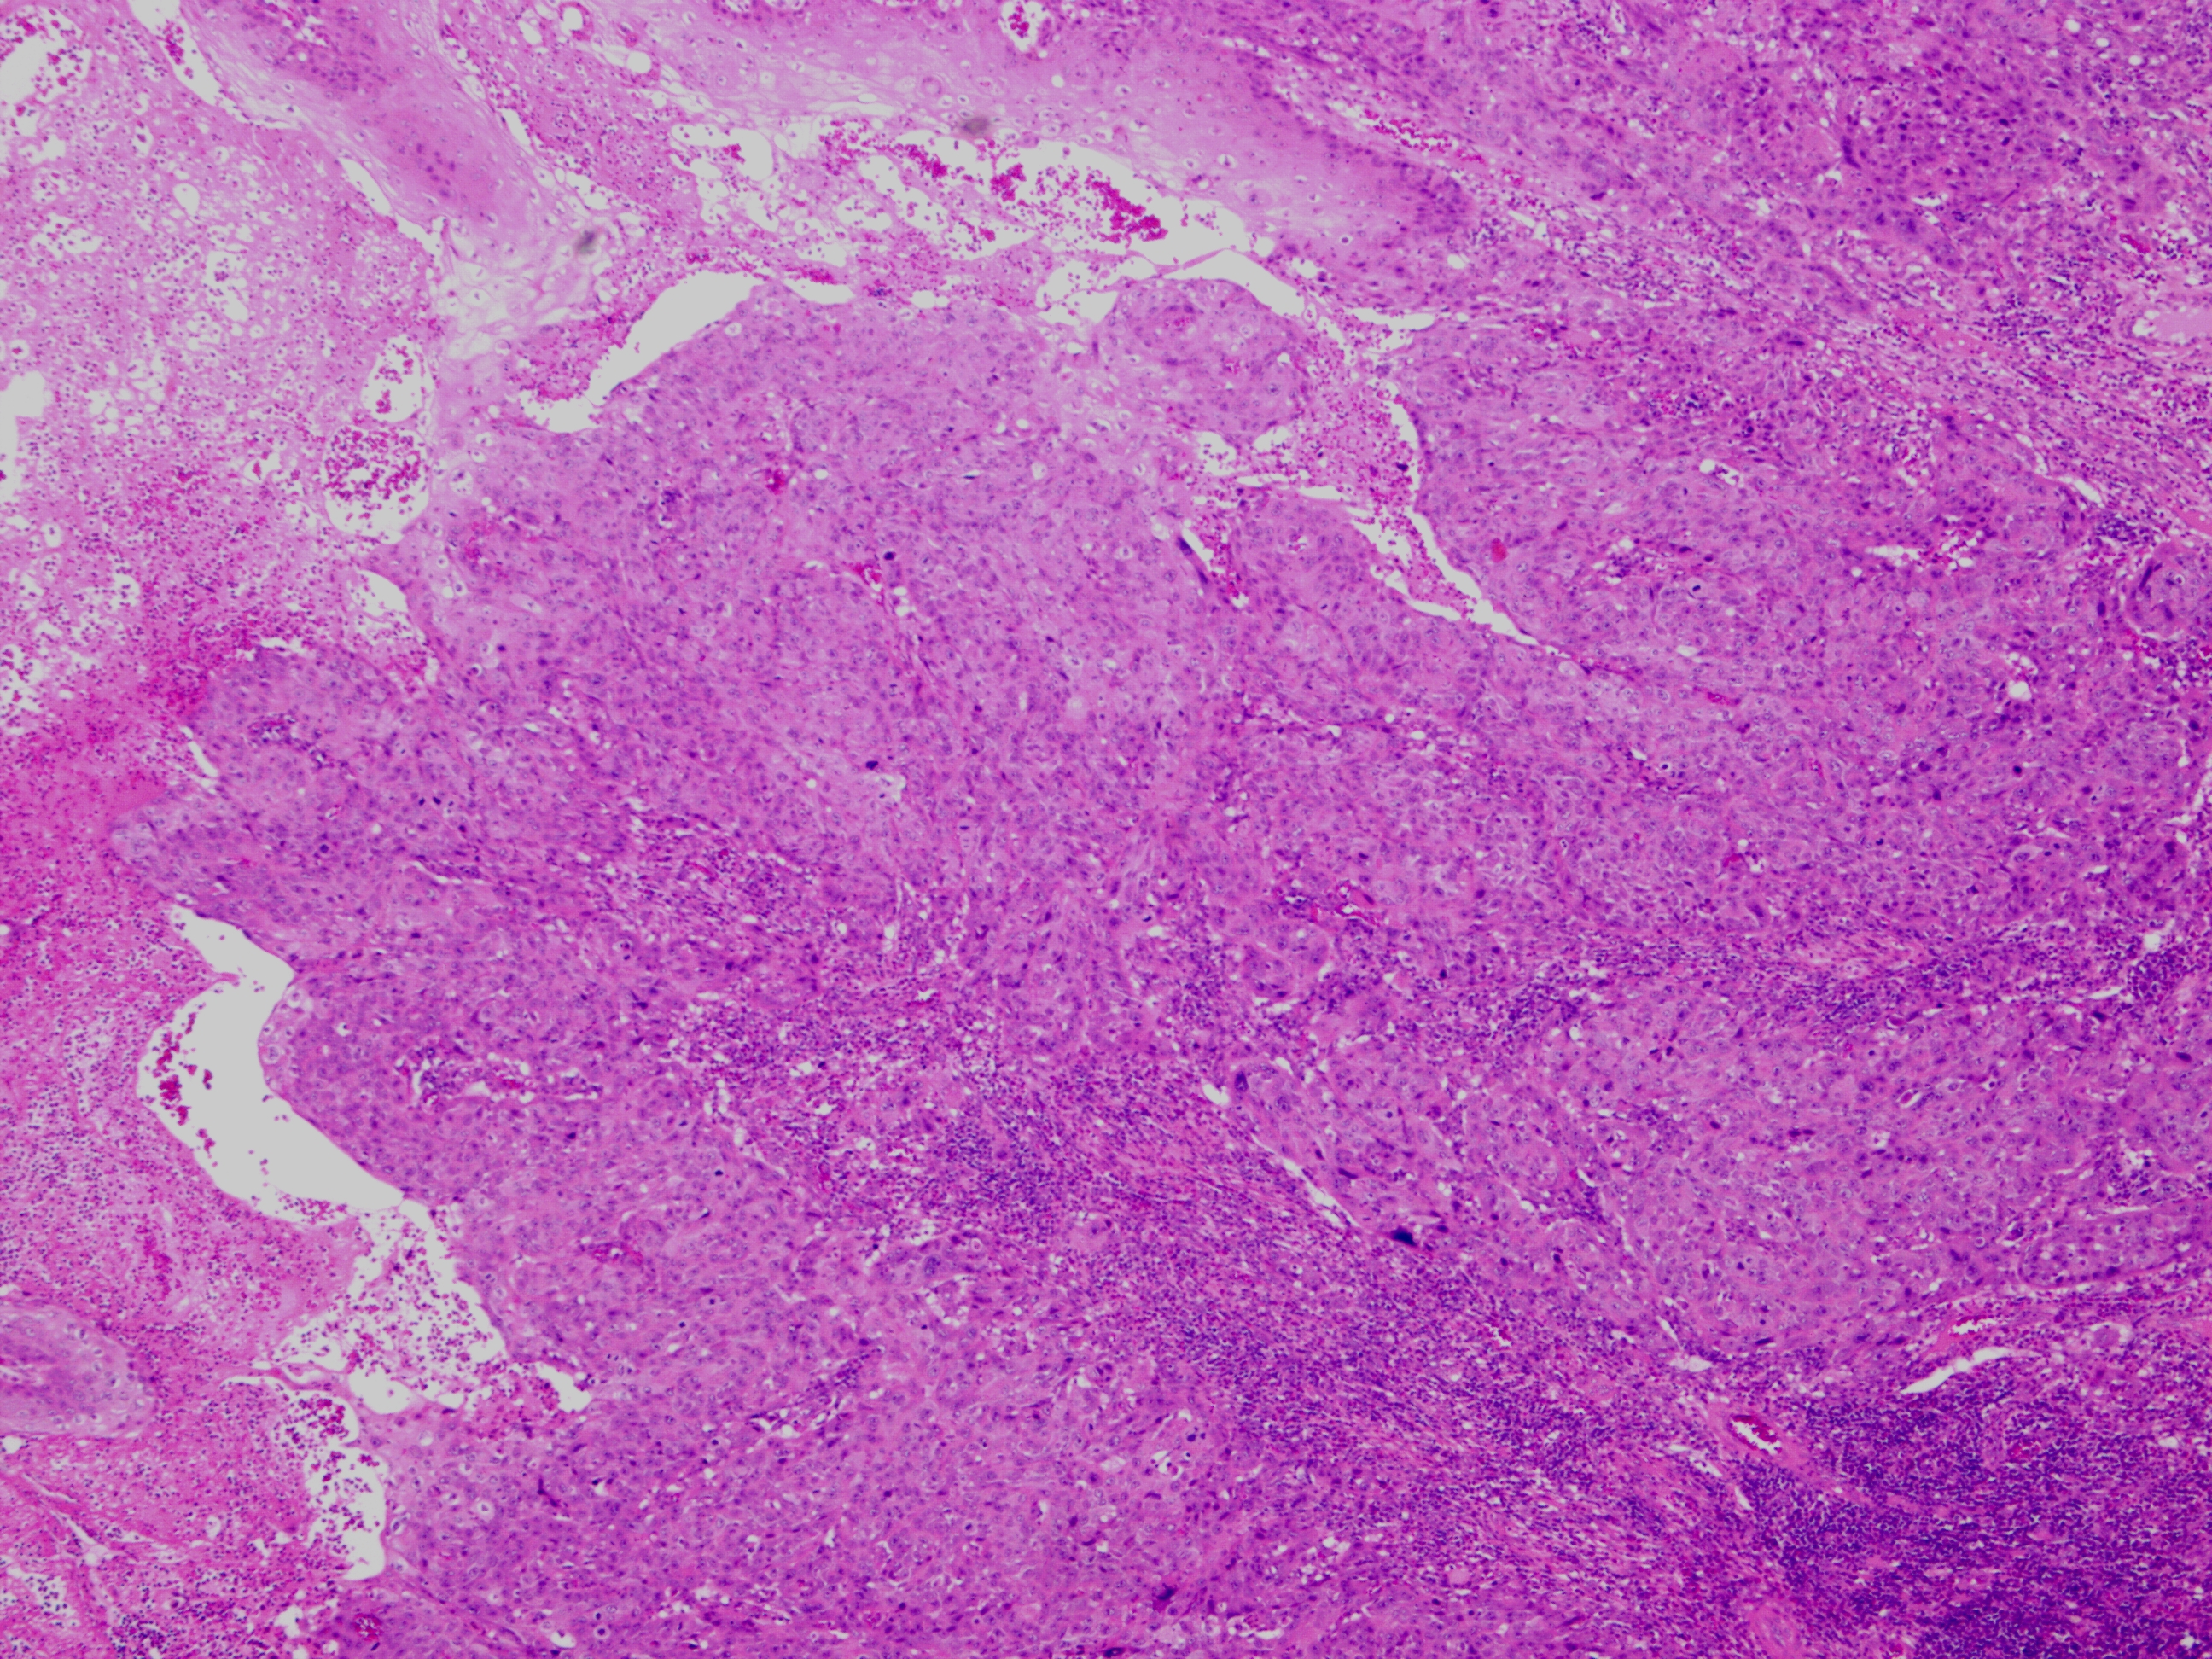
(H&E, original magnification ×40)
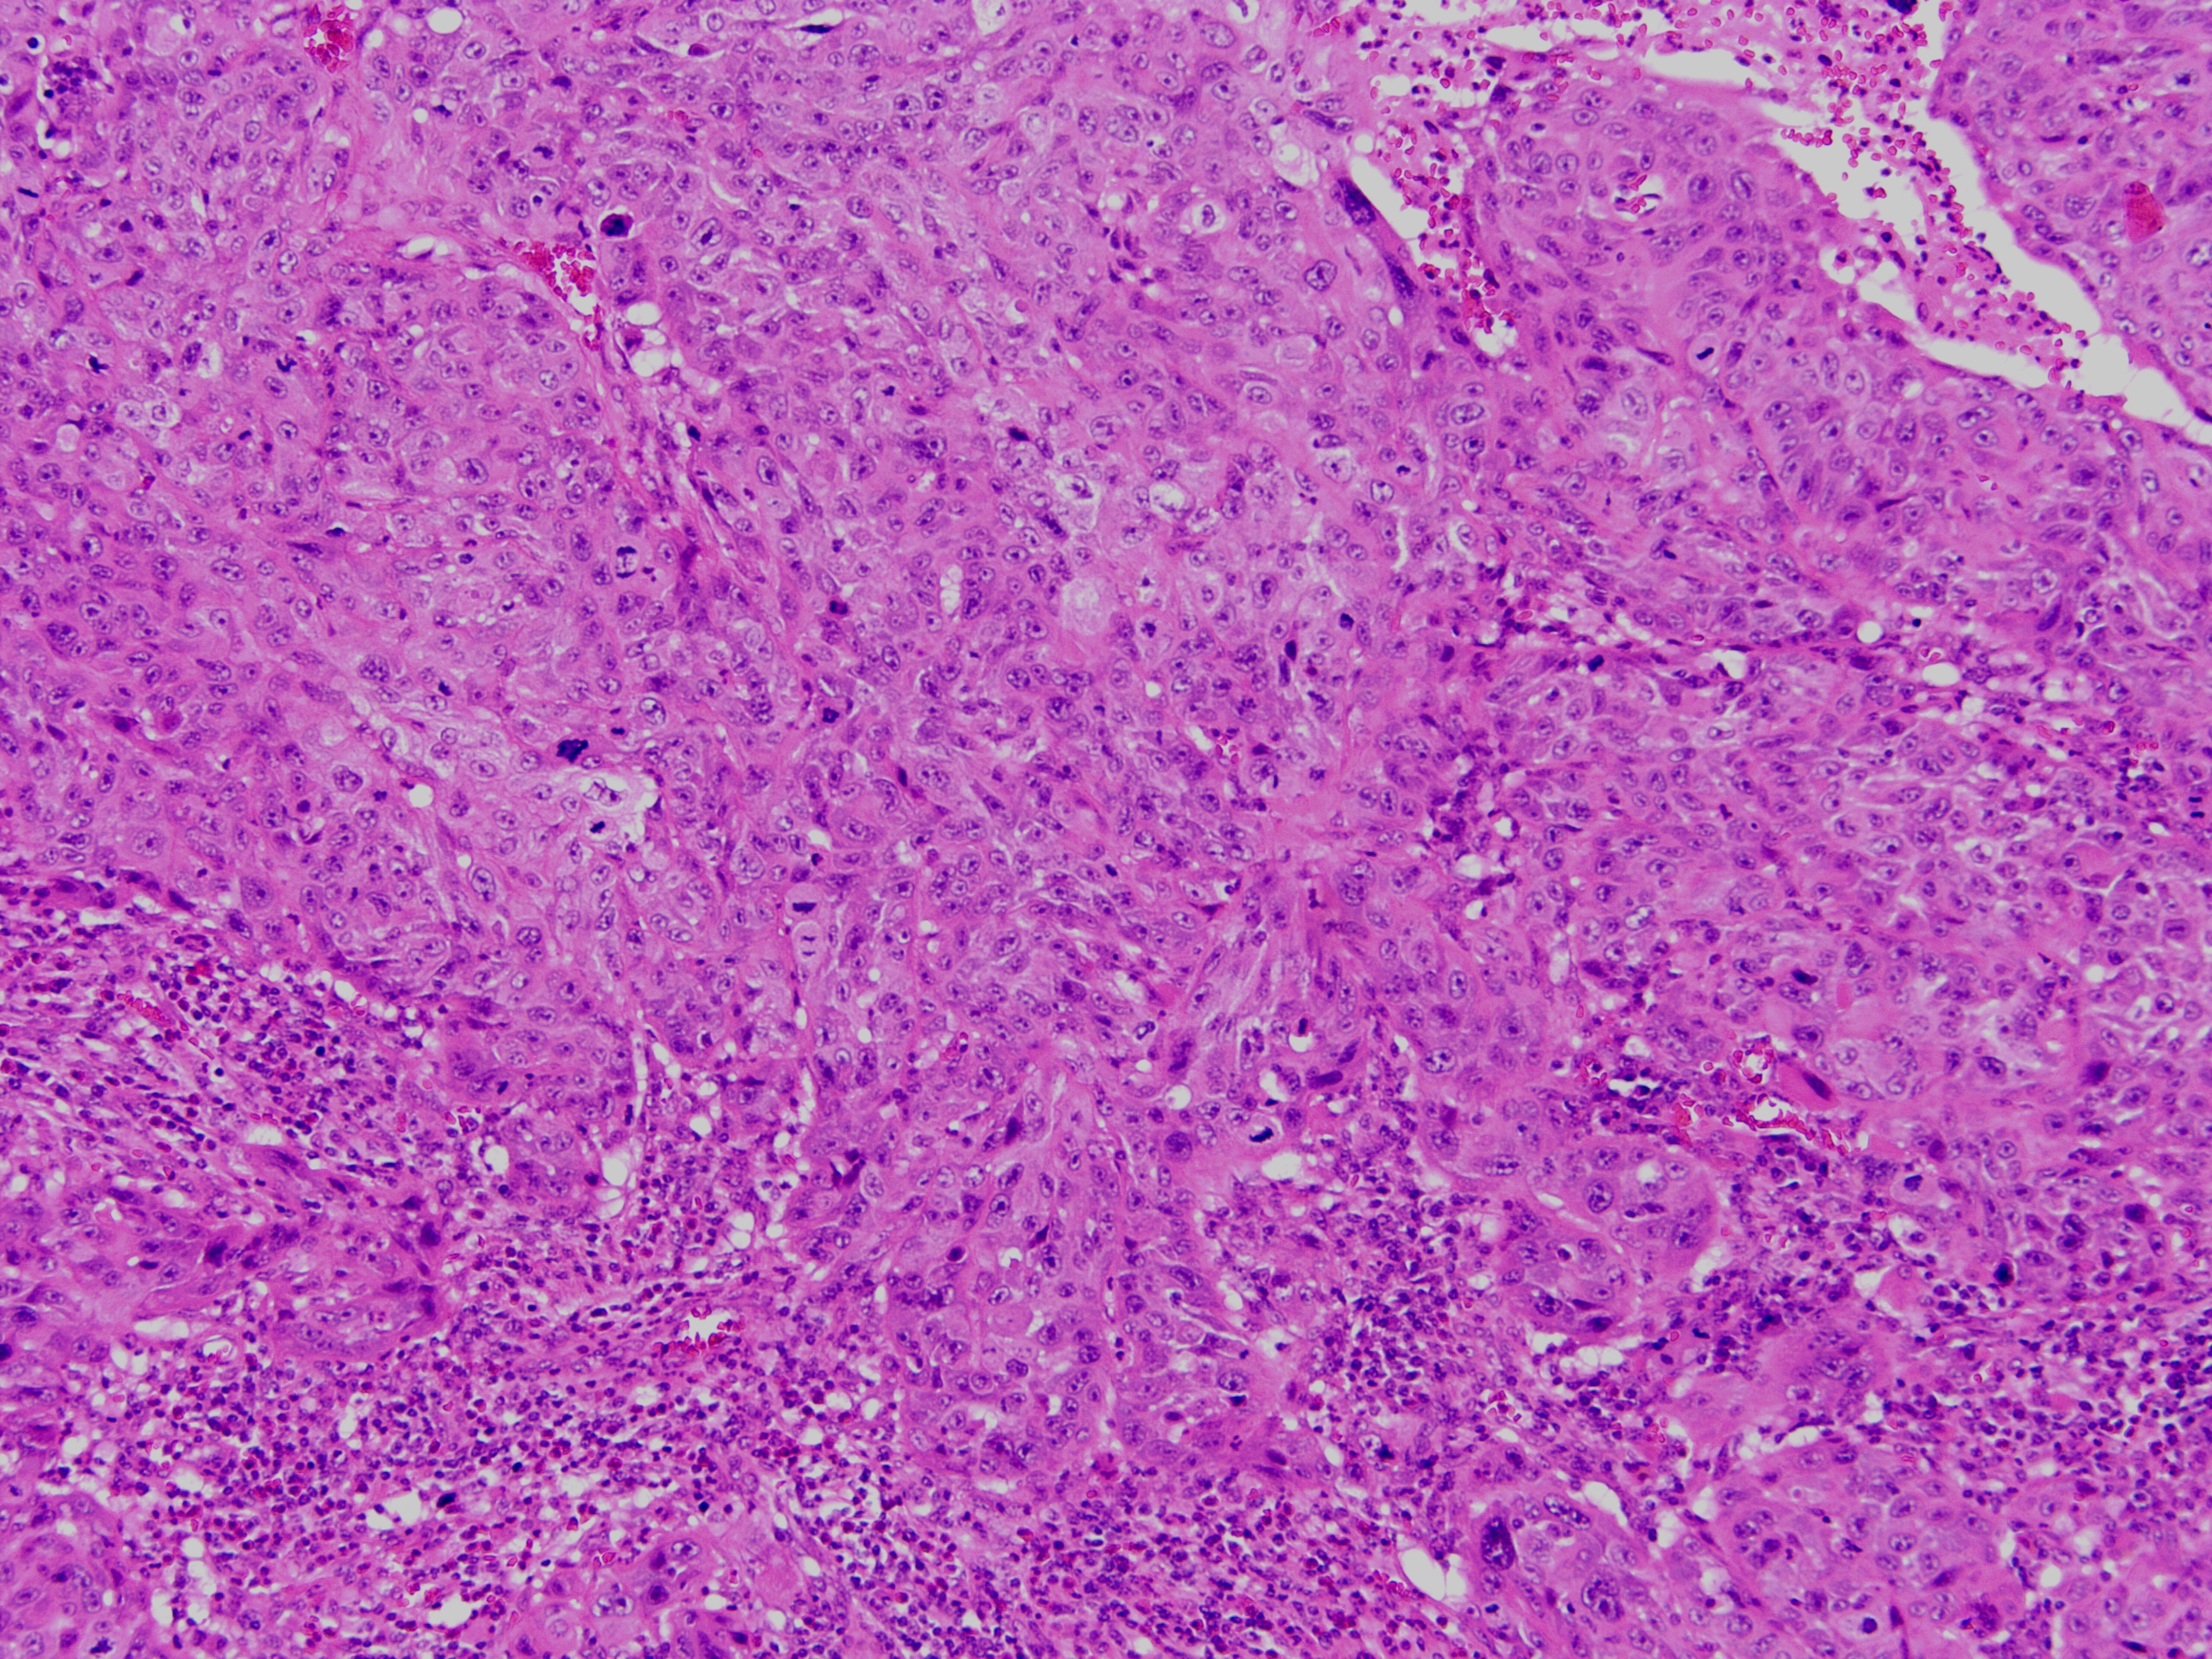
(H&E, original magnification ×100)
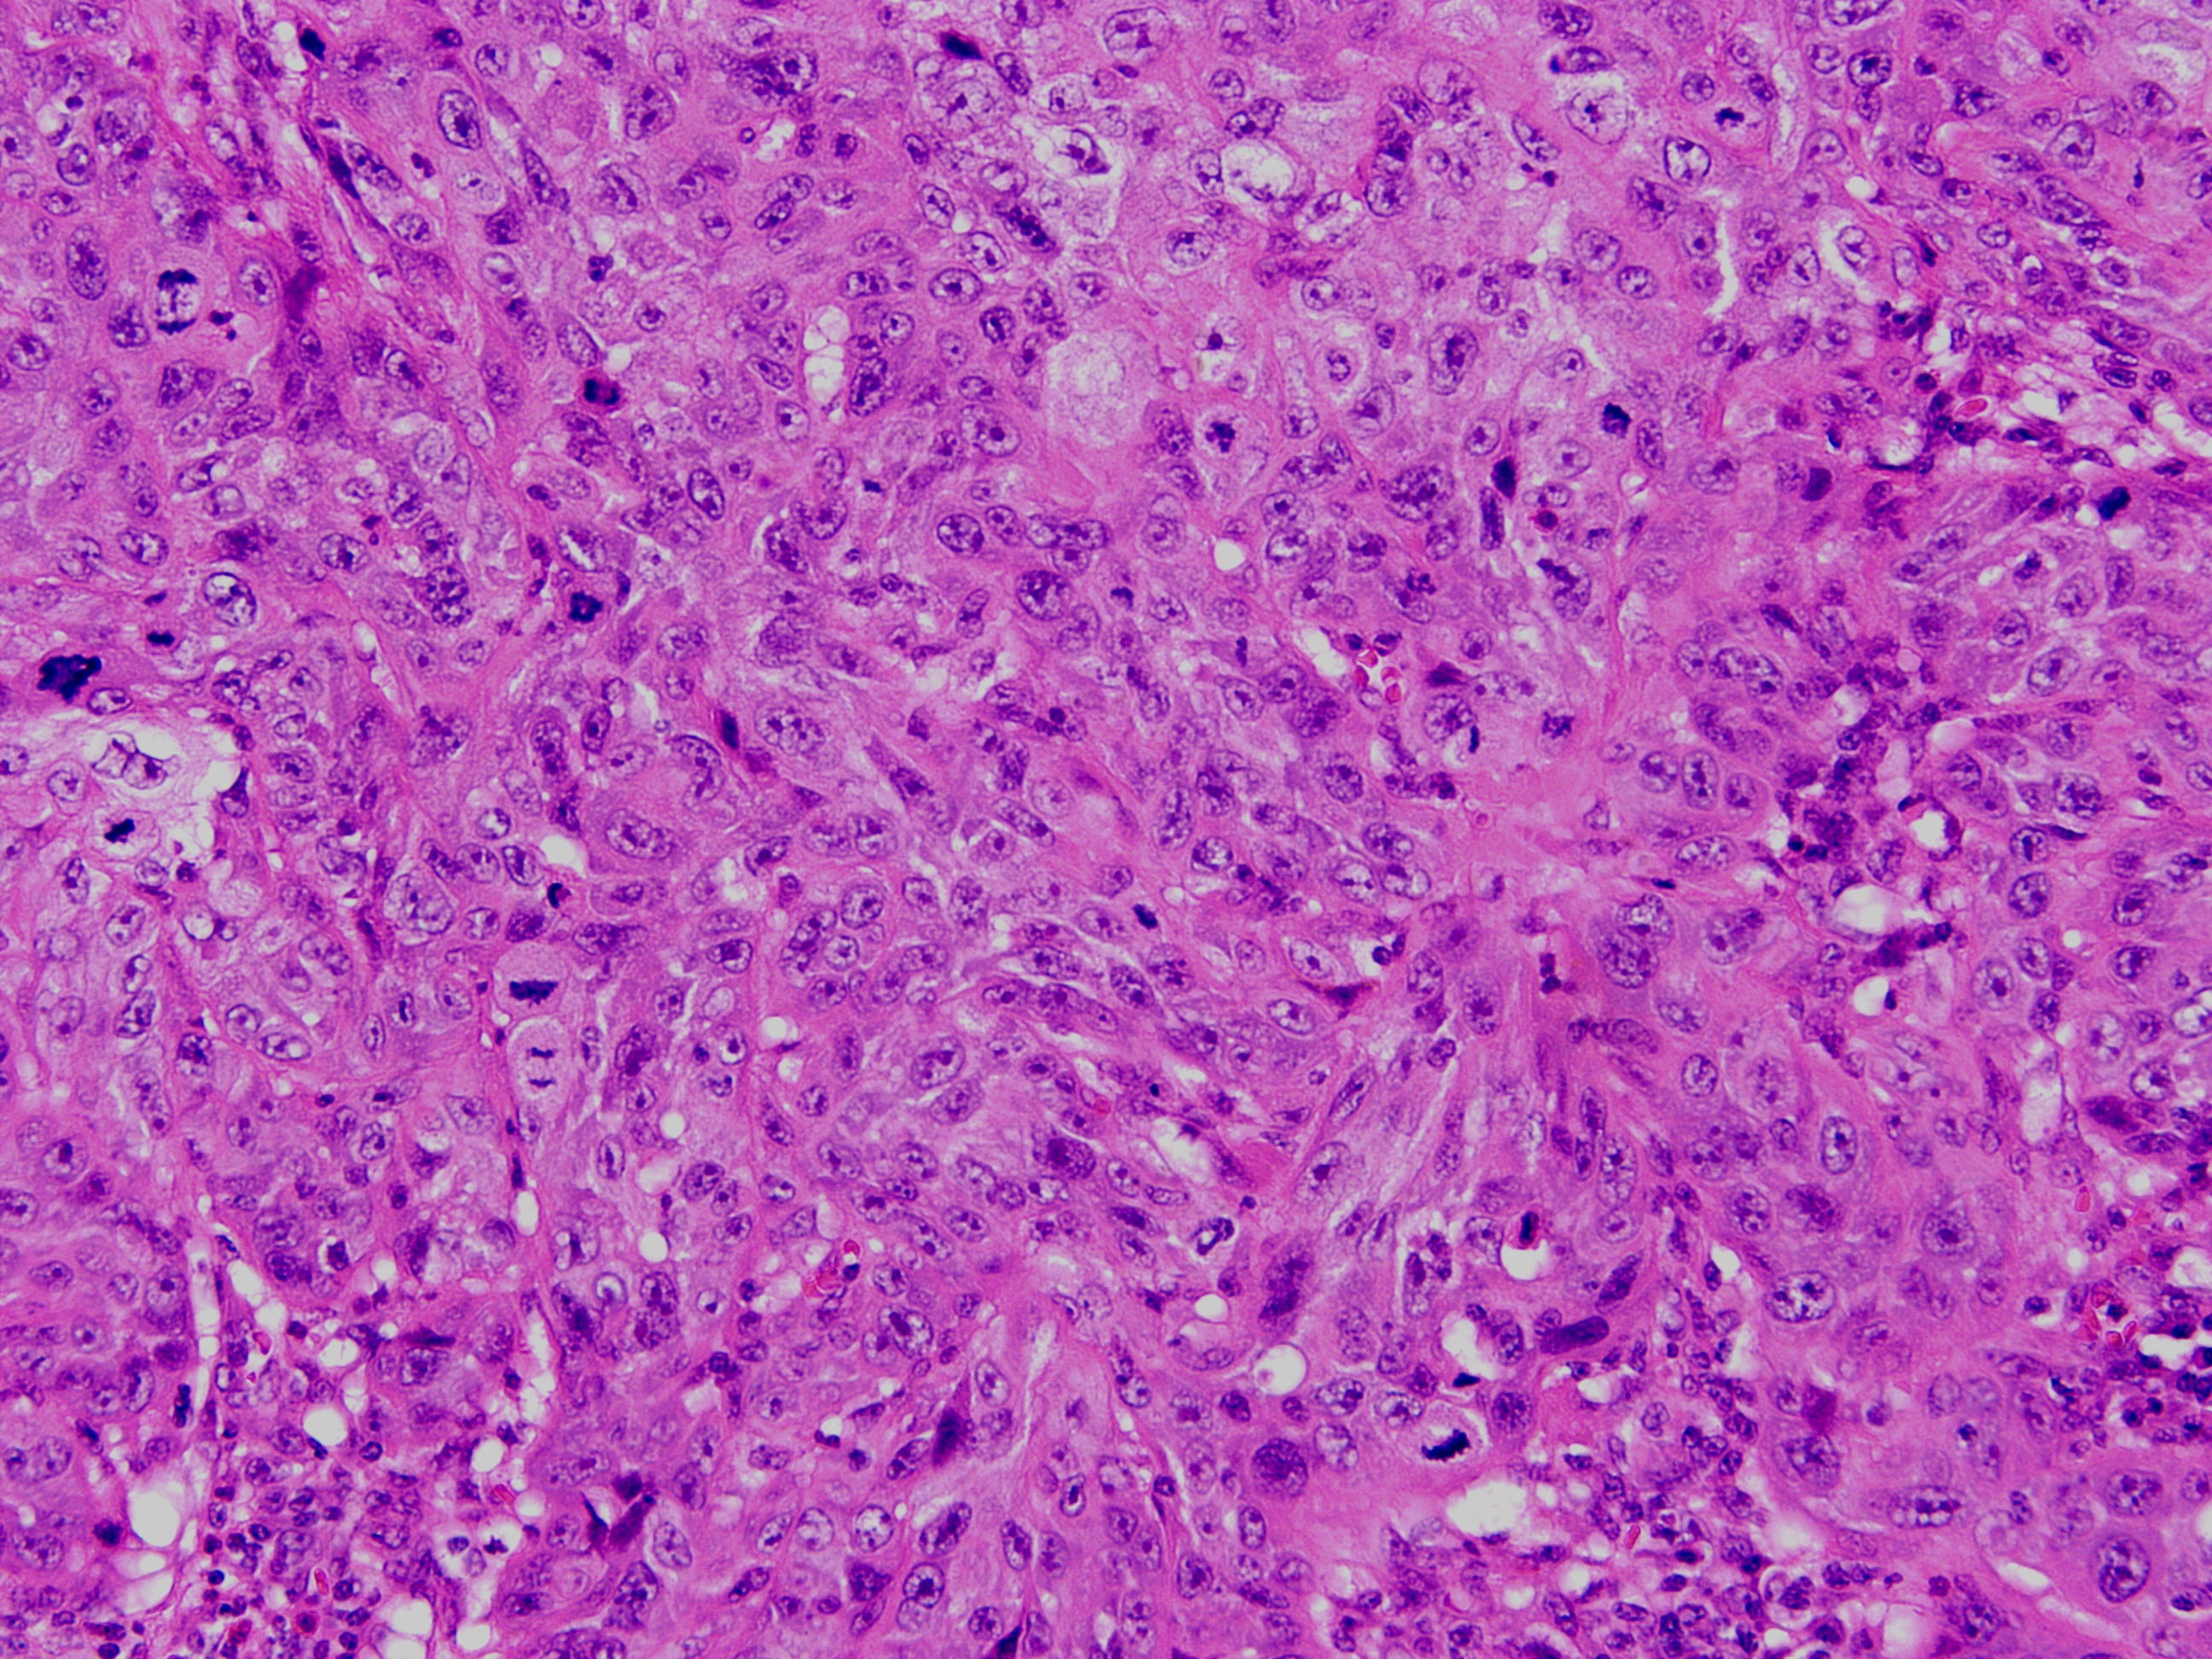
(H&E, original magnification ×200)
Hematoxylin and eosin section from the tongue, with the center of the lesion photographed through the microscope.
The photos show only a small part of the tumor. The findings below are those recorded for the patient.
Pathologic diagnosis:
Squamous cell carcinoma, moderately differentiated.
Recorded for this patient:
The record does not list perineural invasion, vascular invasion or regional lymph node metastasis. The record gives the resection margin as negative.